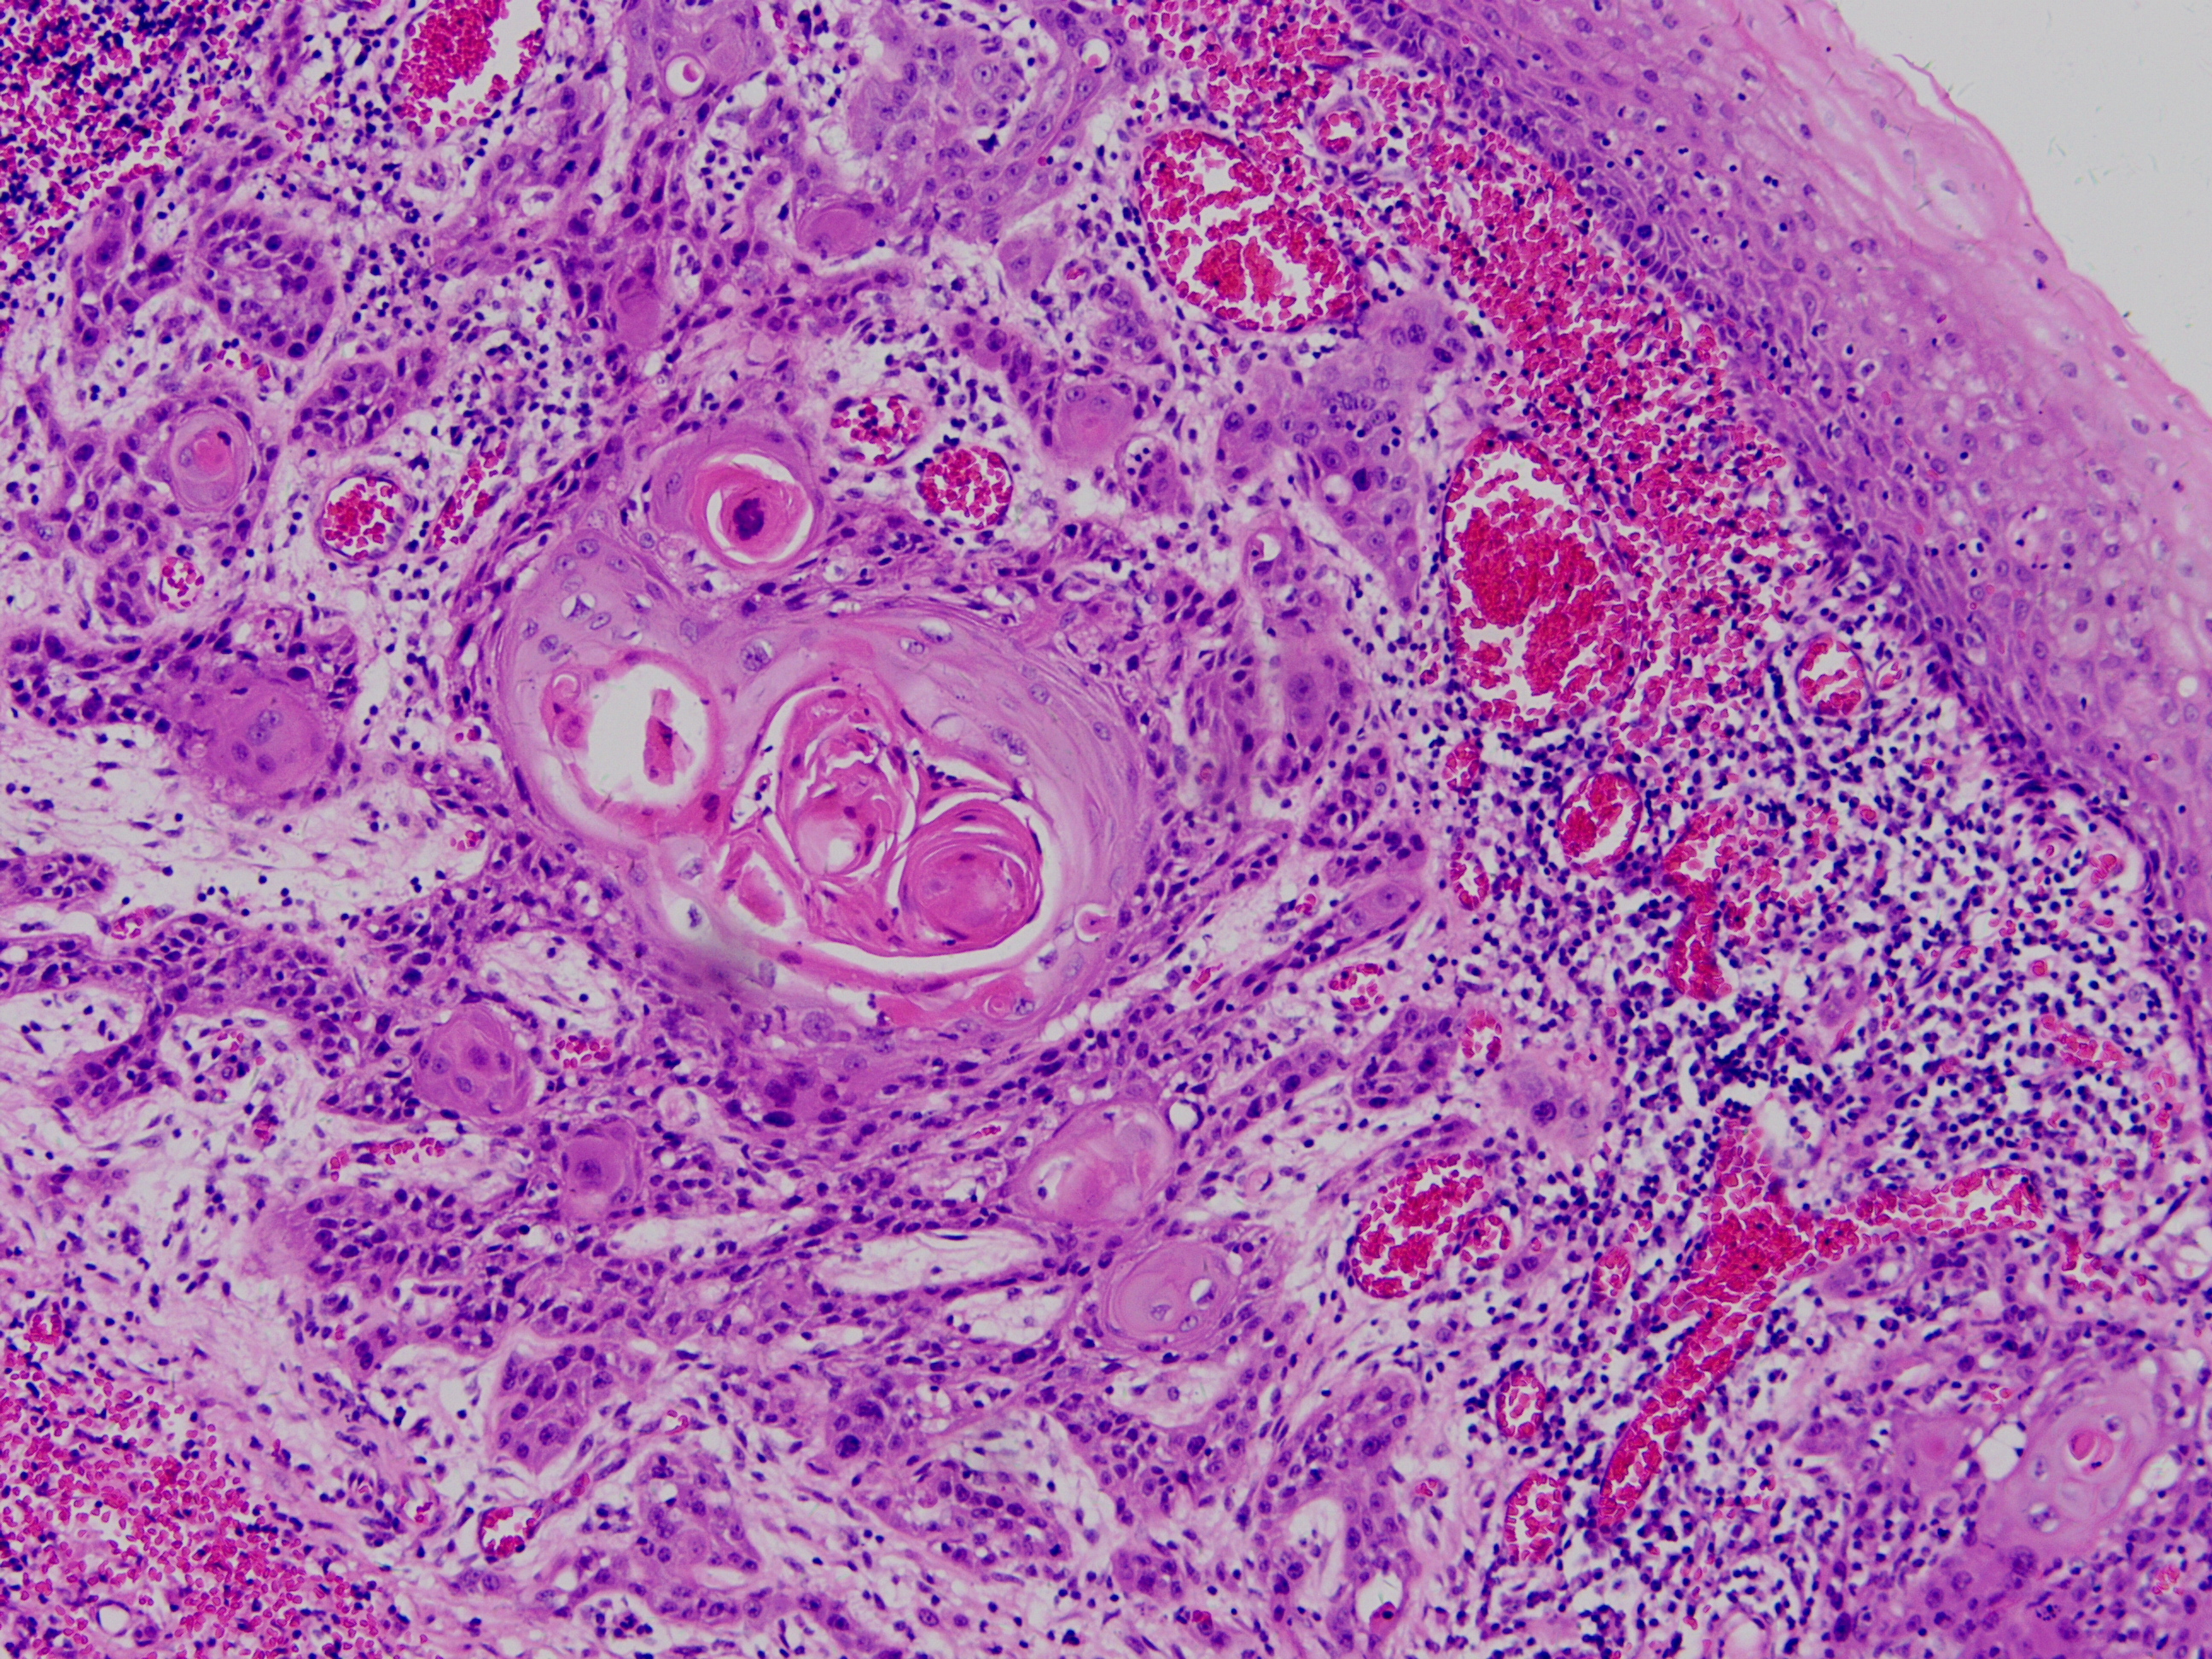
View 1: original magnification x100.
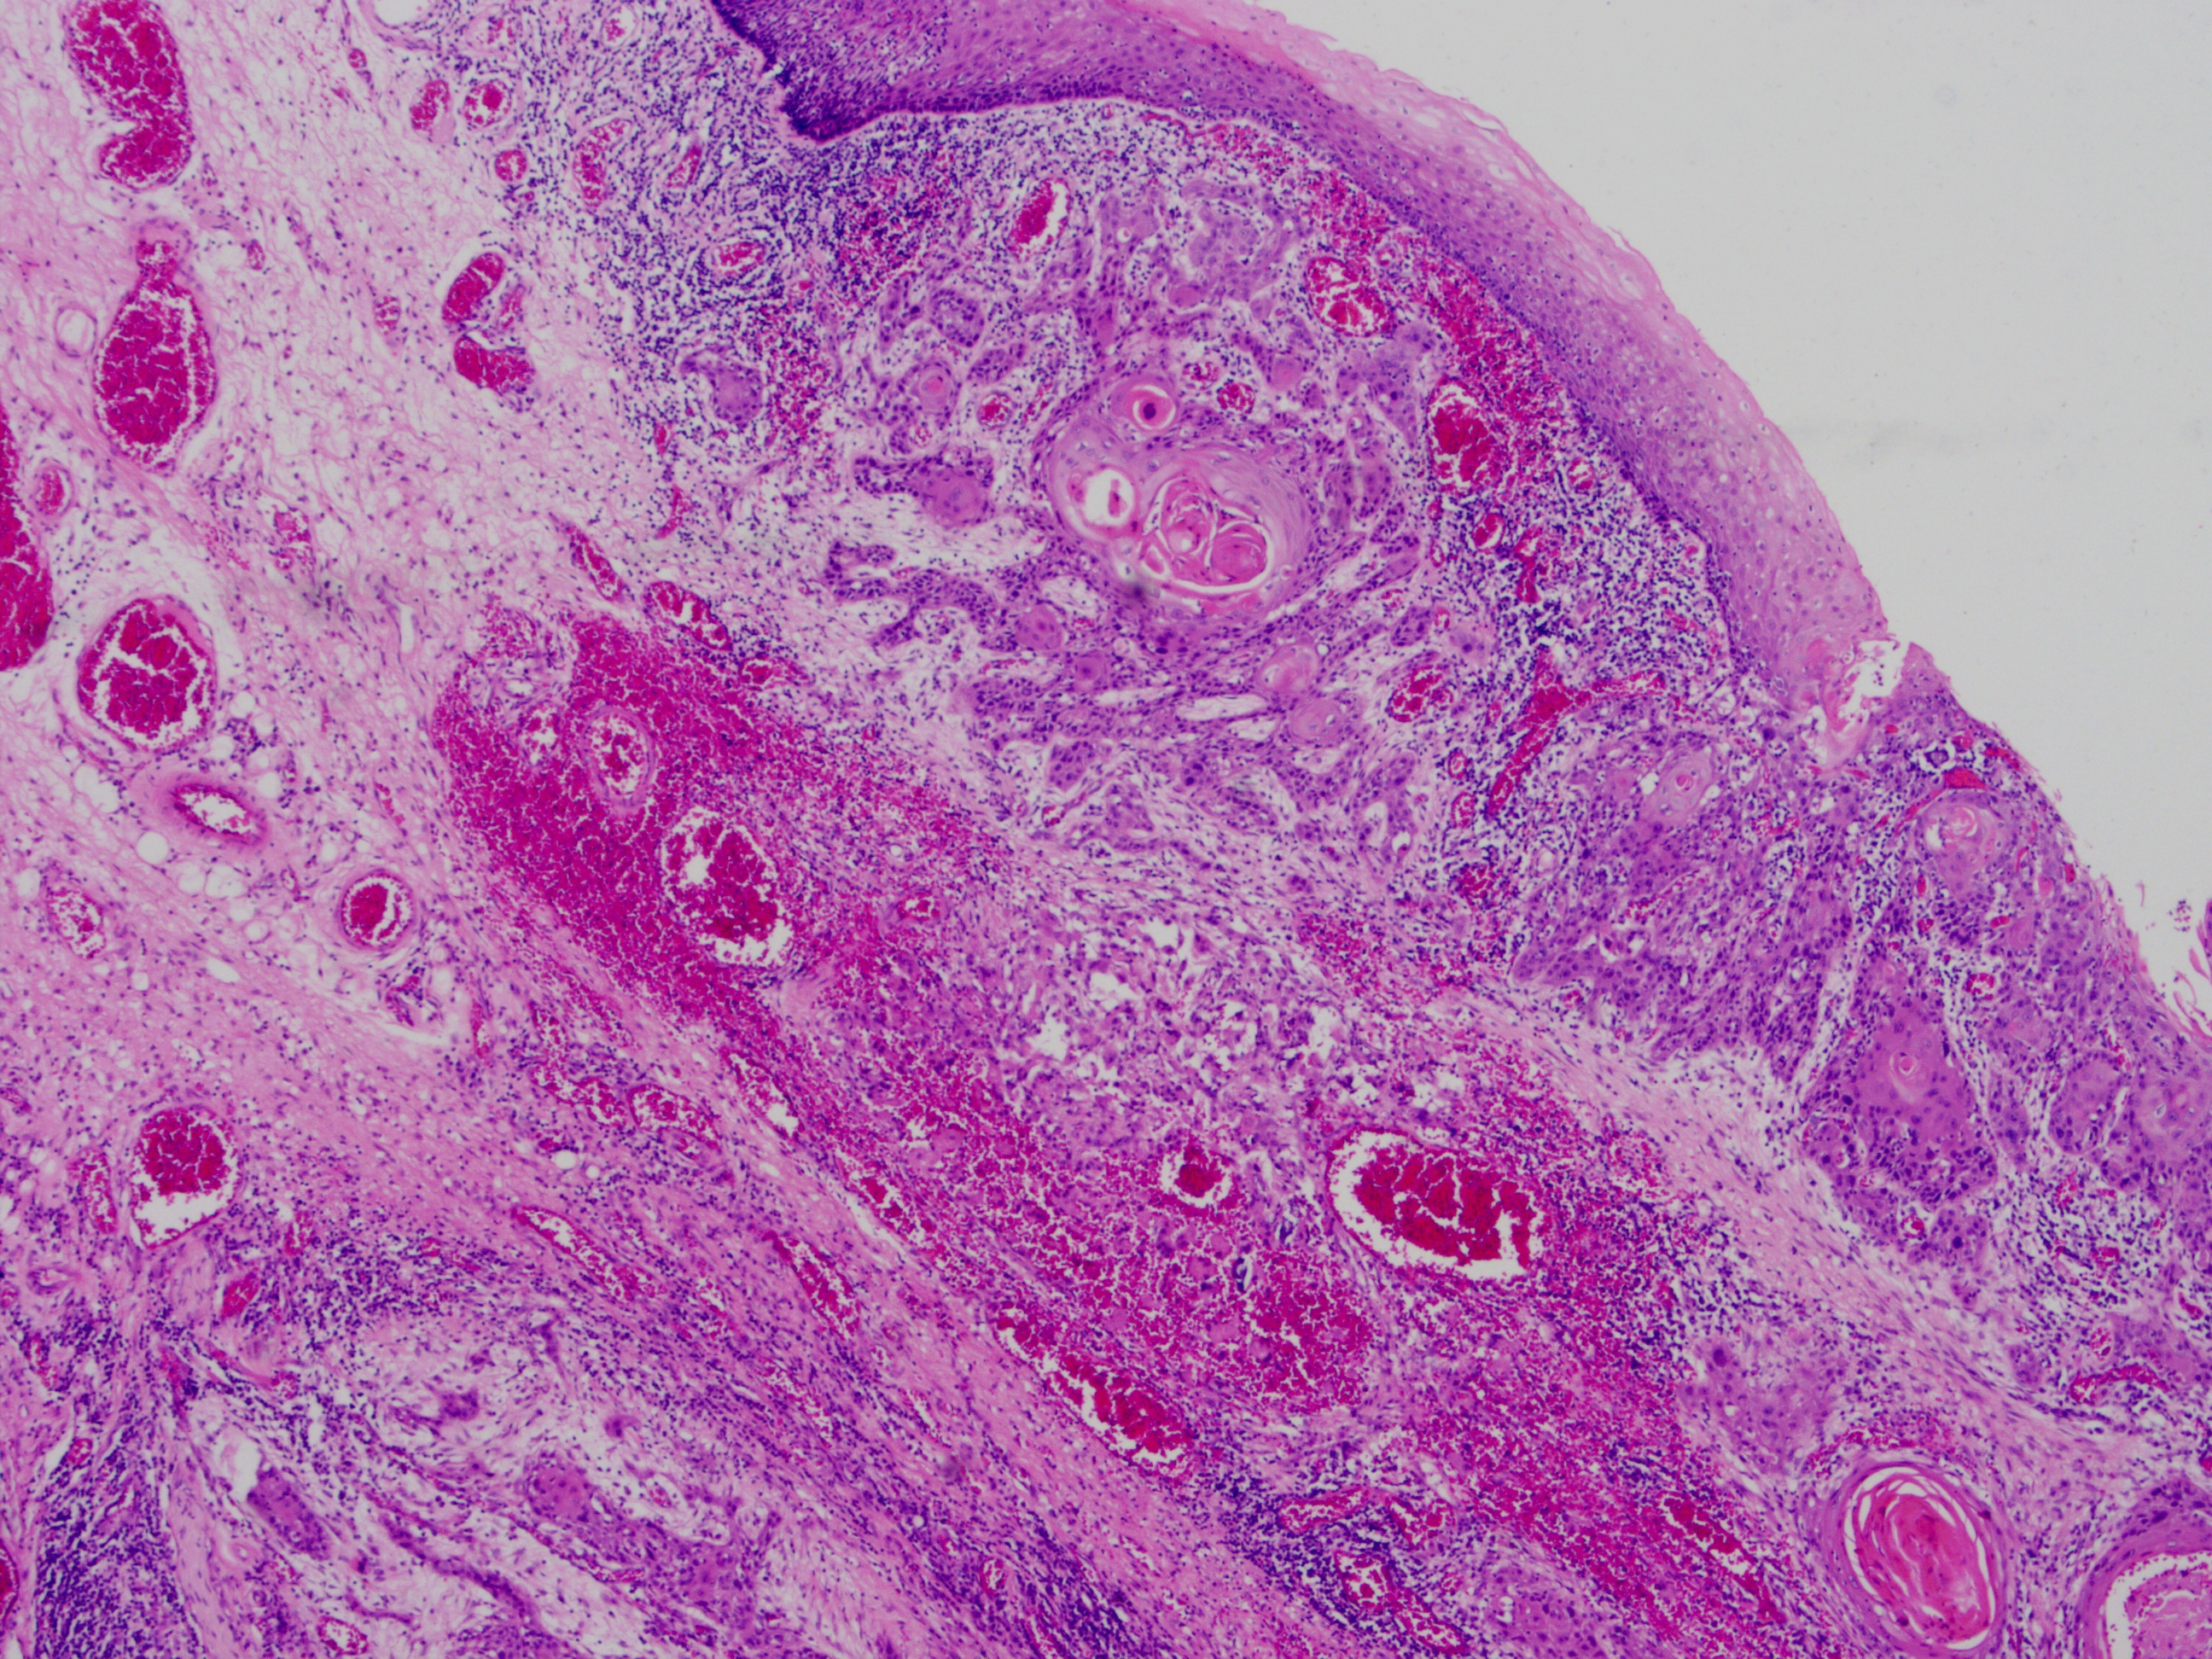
View 2: original magnification x40.
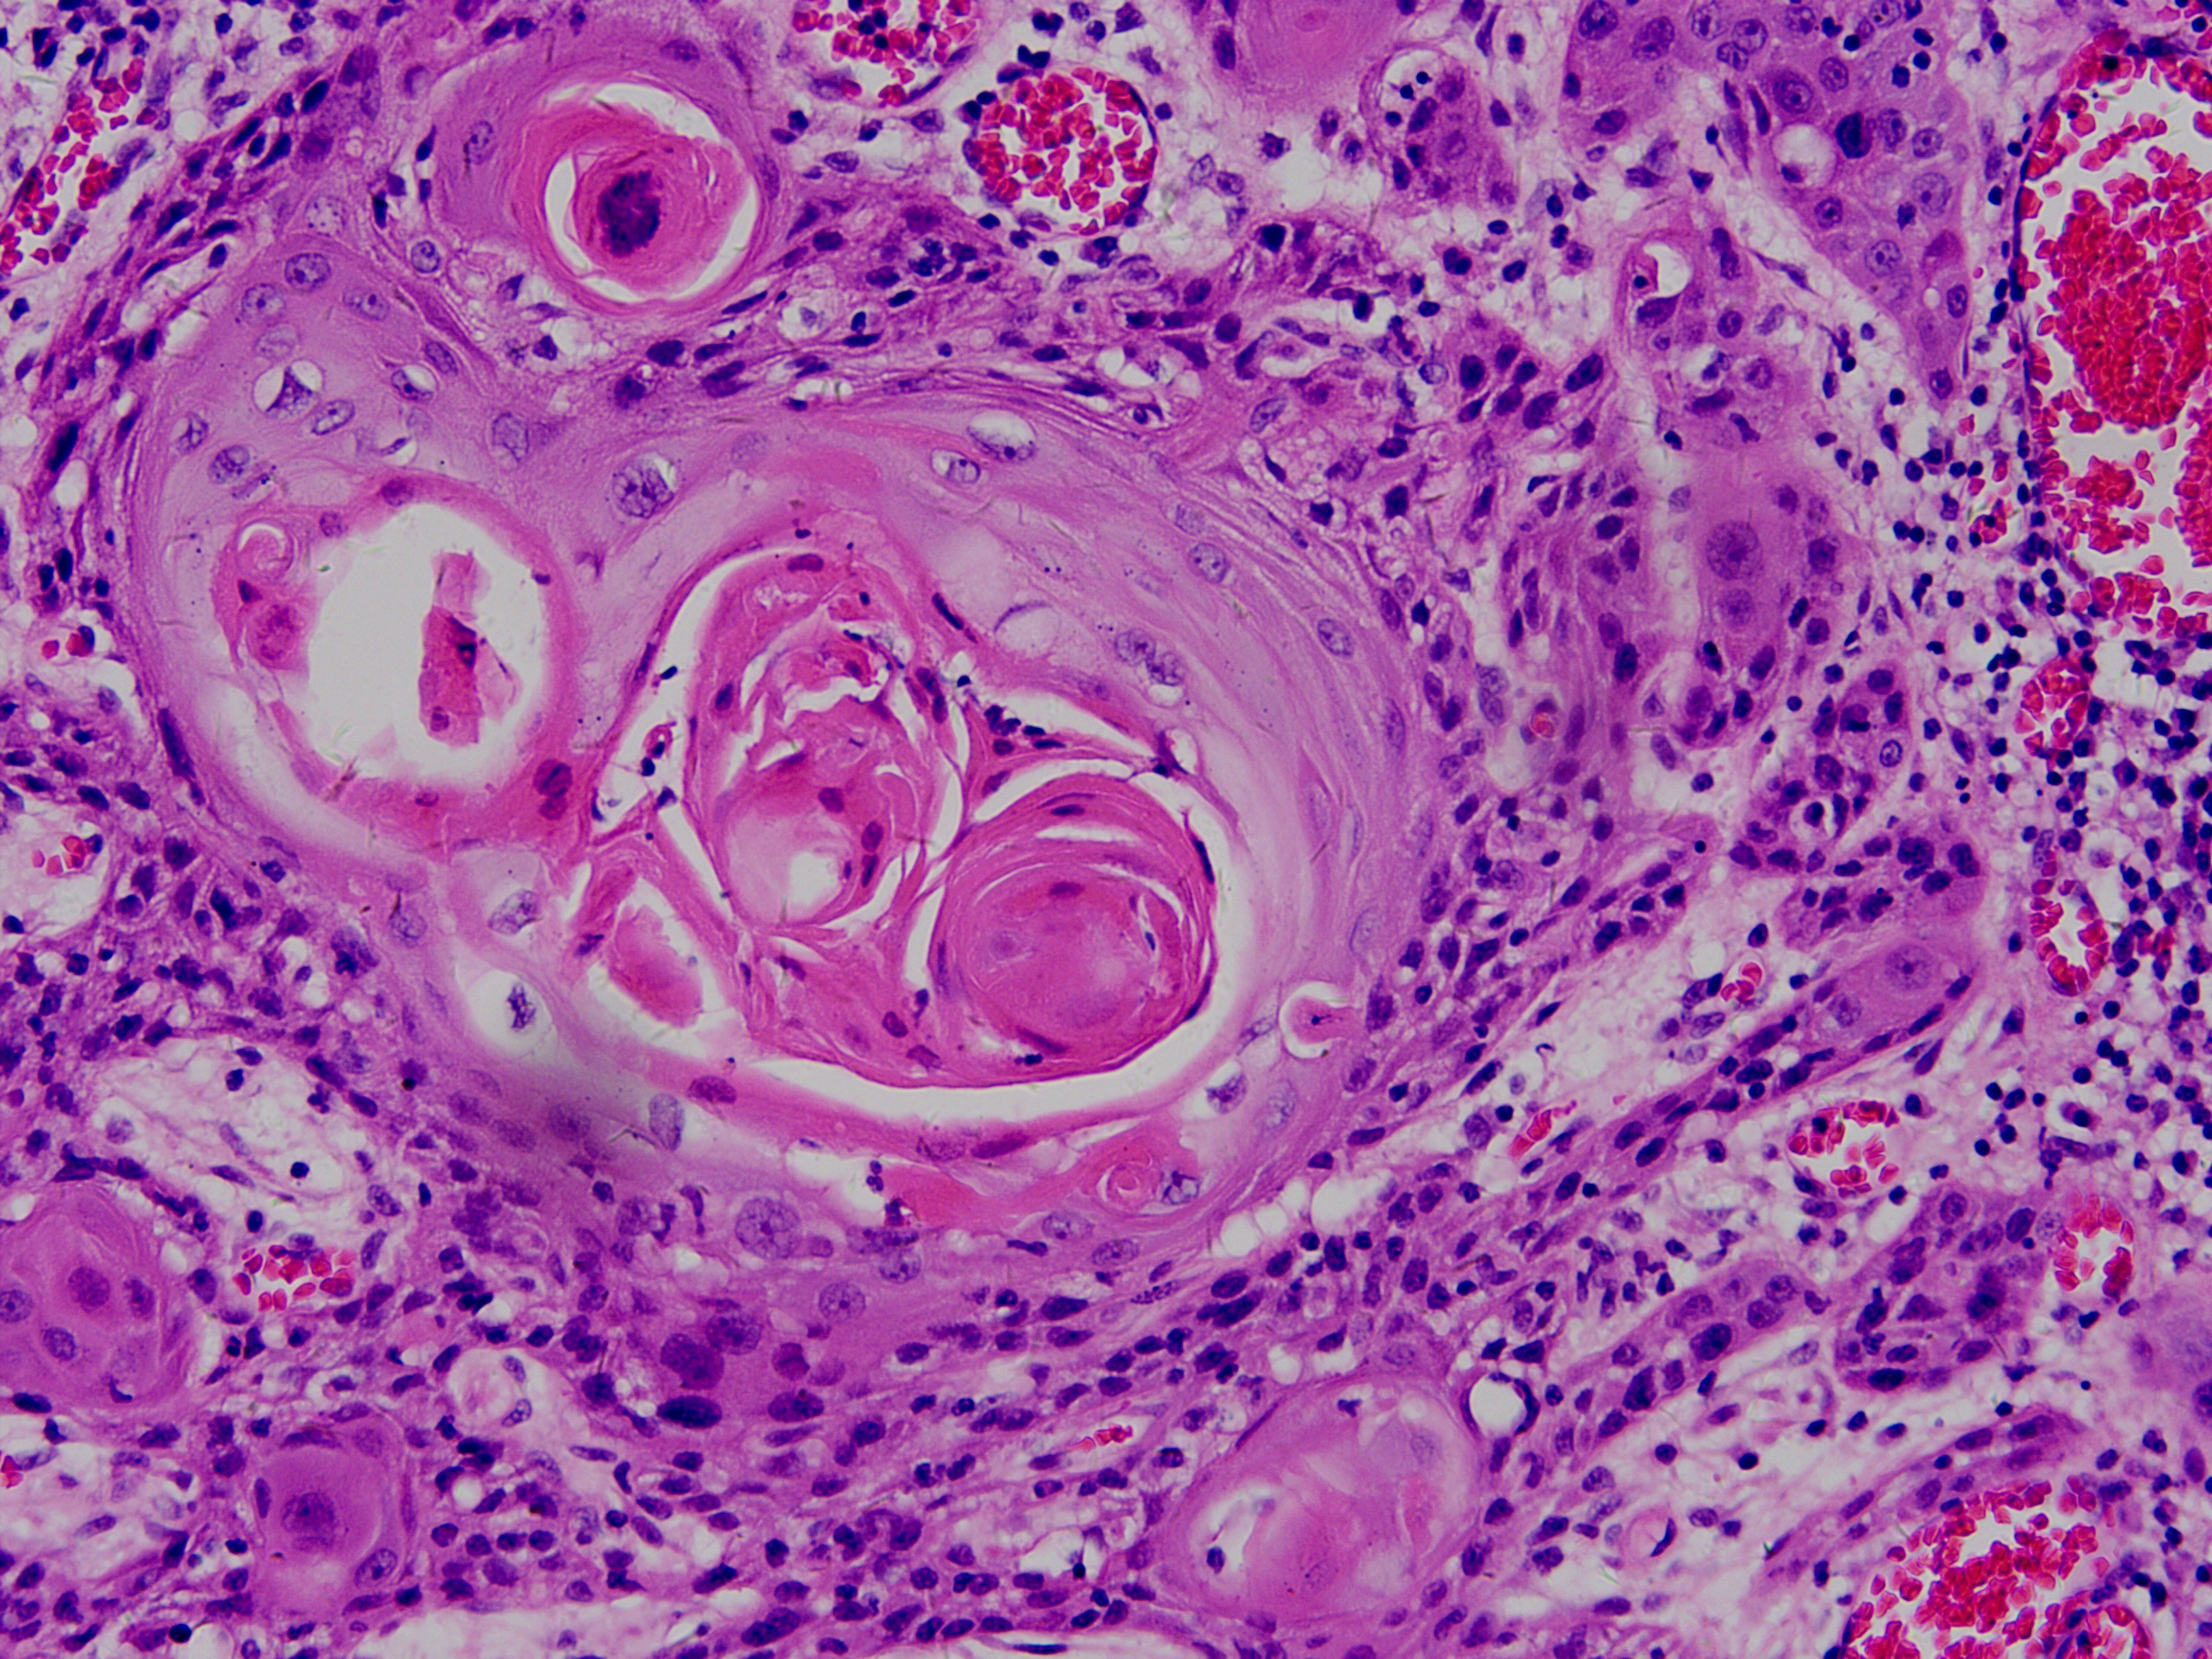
View 3: original magnification x200.
Formalin-fixed, paraffin-embedded tissue from the gingiva or jaw, stained with H&E; three views of one area from the lesion.
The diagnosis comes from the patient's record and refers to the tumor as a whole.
Pathology gave a diagnosis of oral squamous cell carcinoma.